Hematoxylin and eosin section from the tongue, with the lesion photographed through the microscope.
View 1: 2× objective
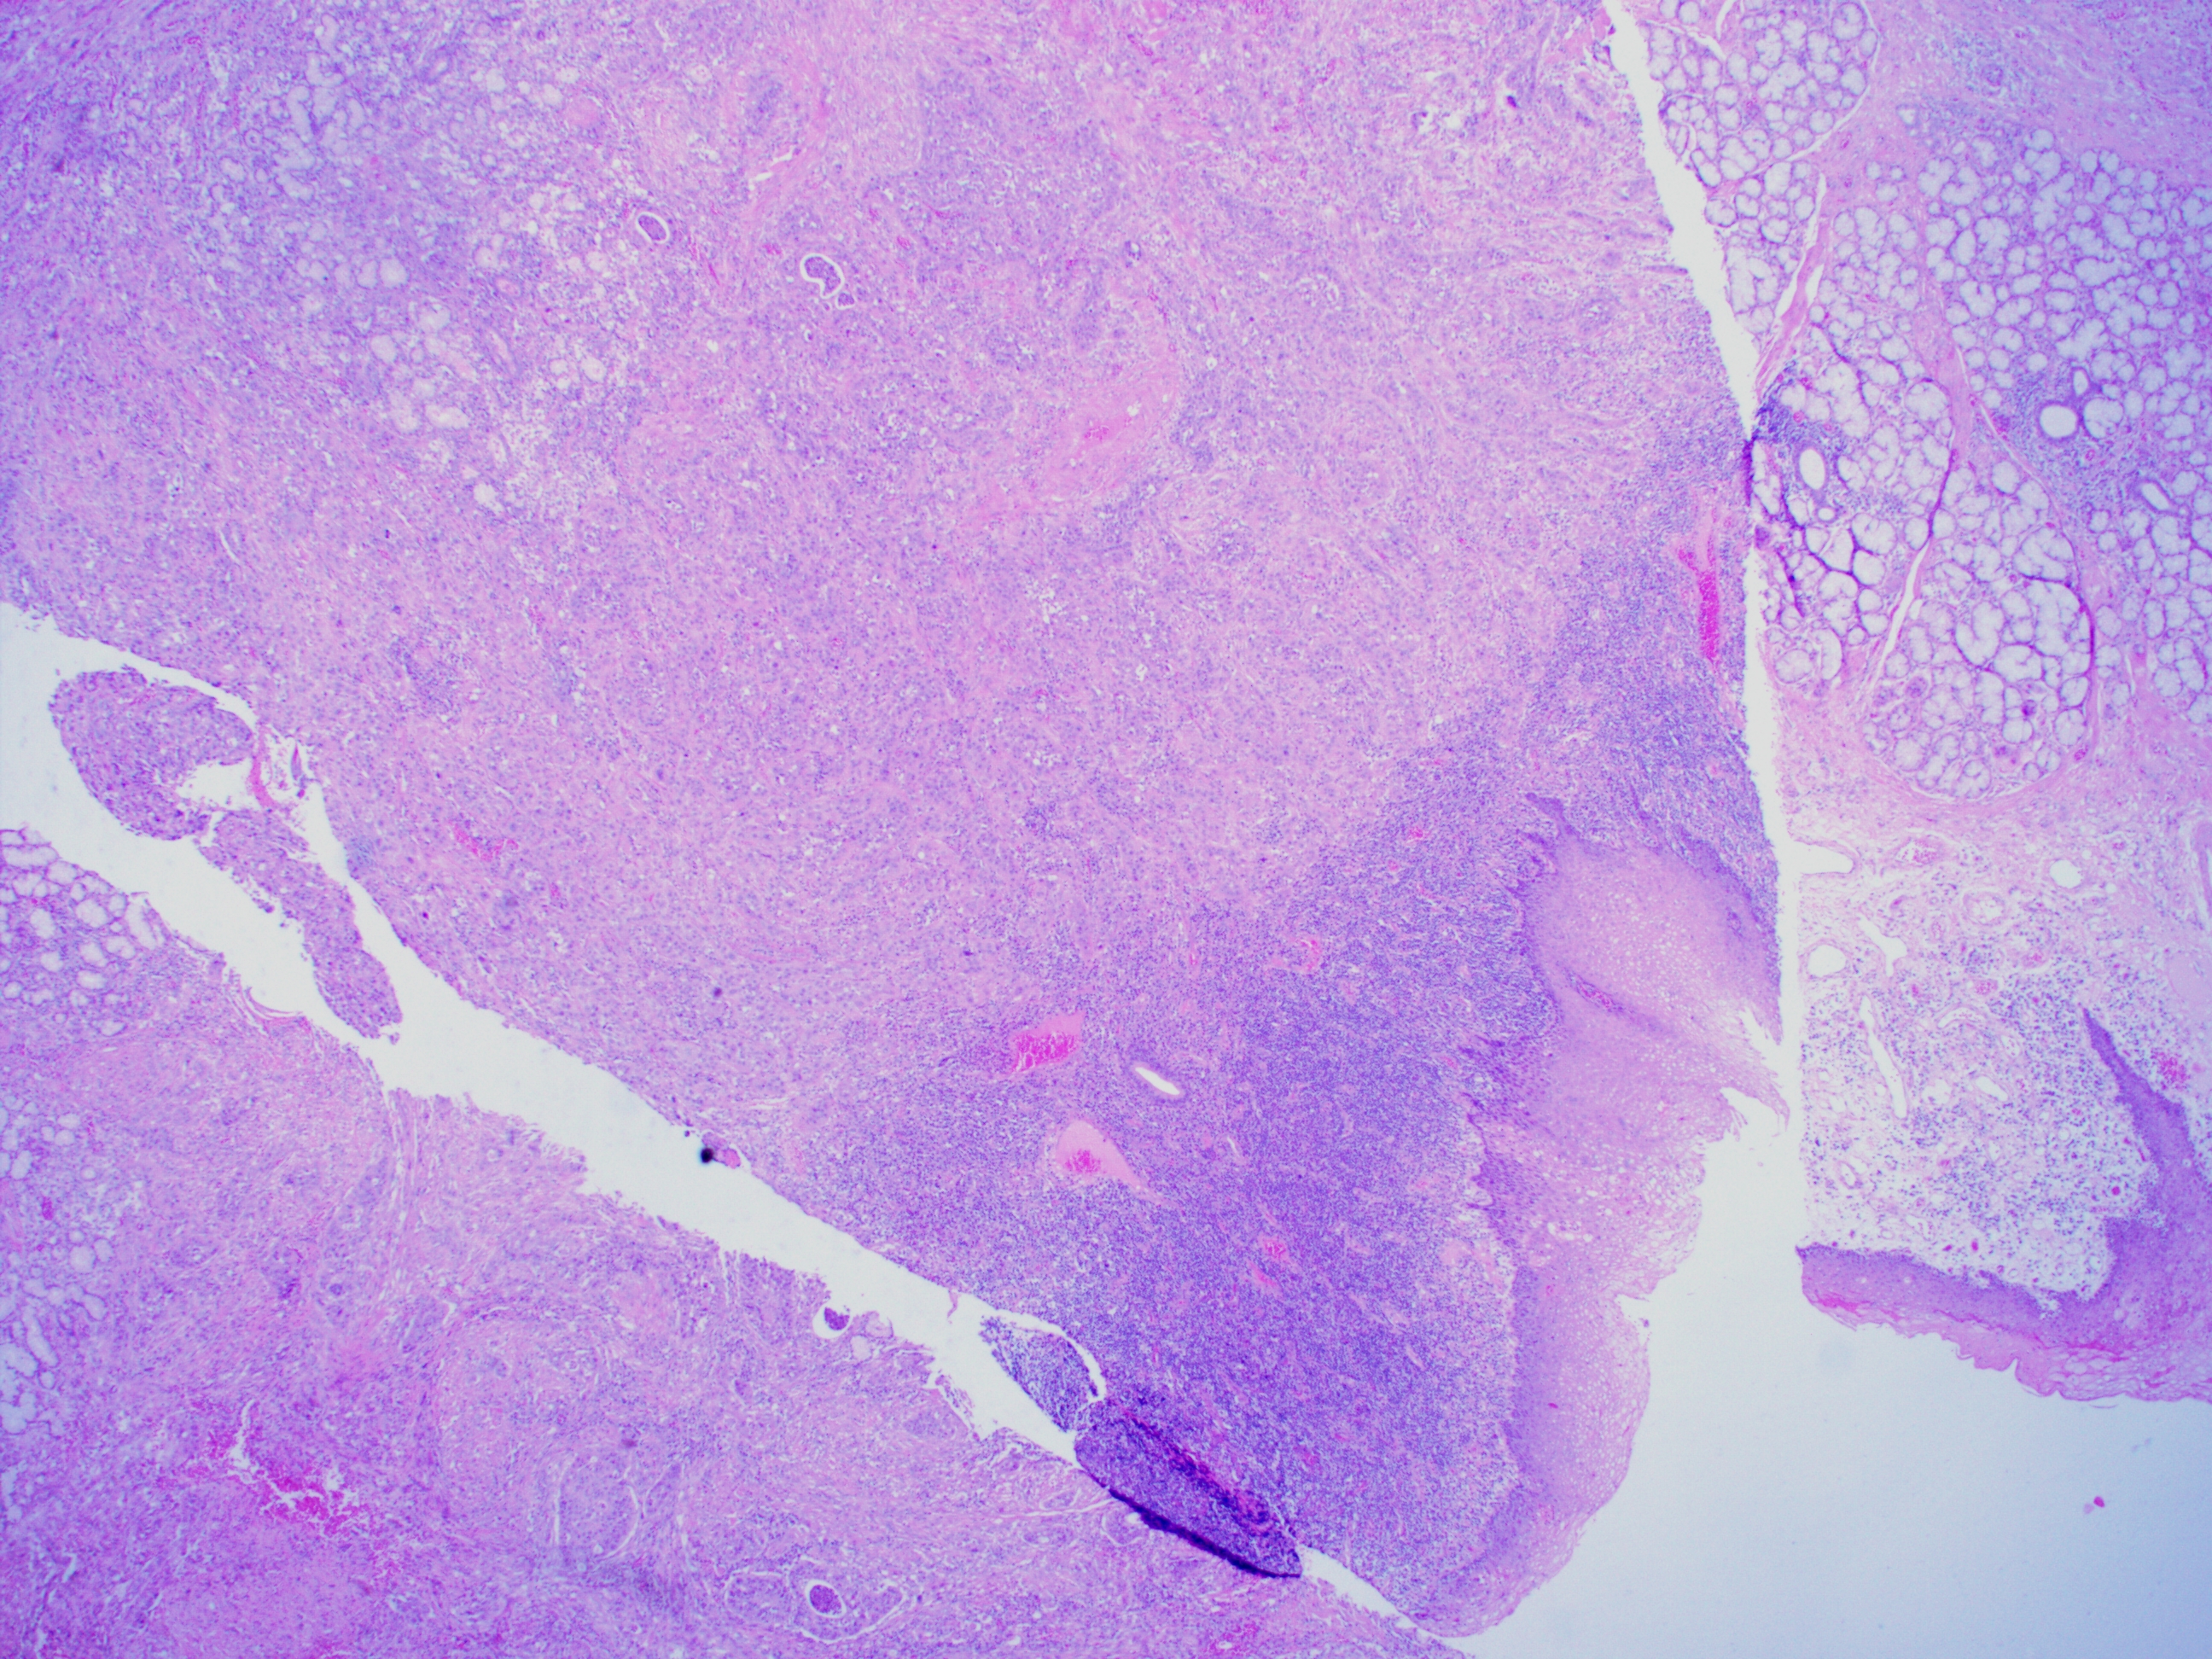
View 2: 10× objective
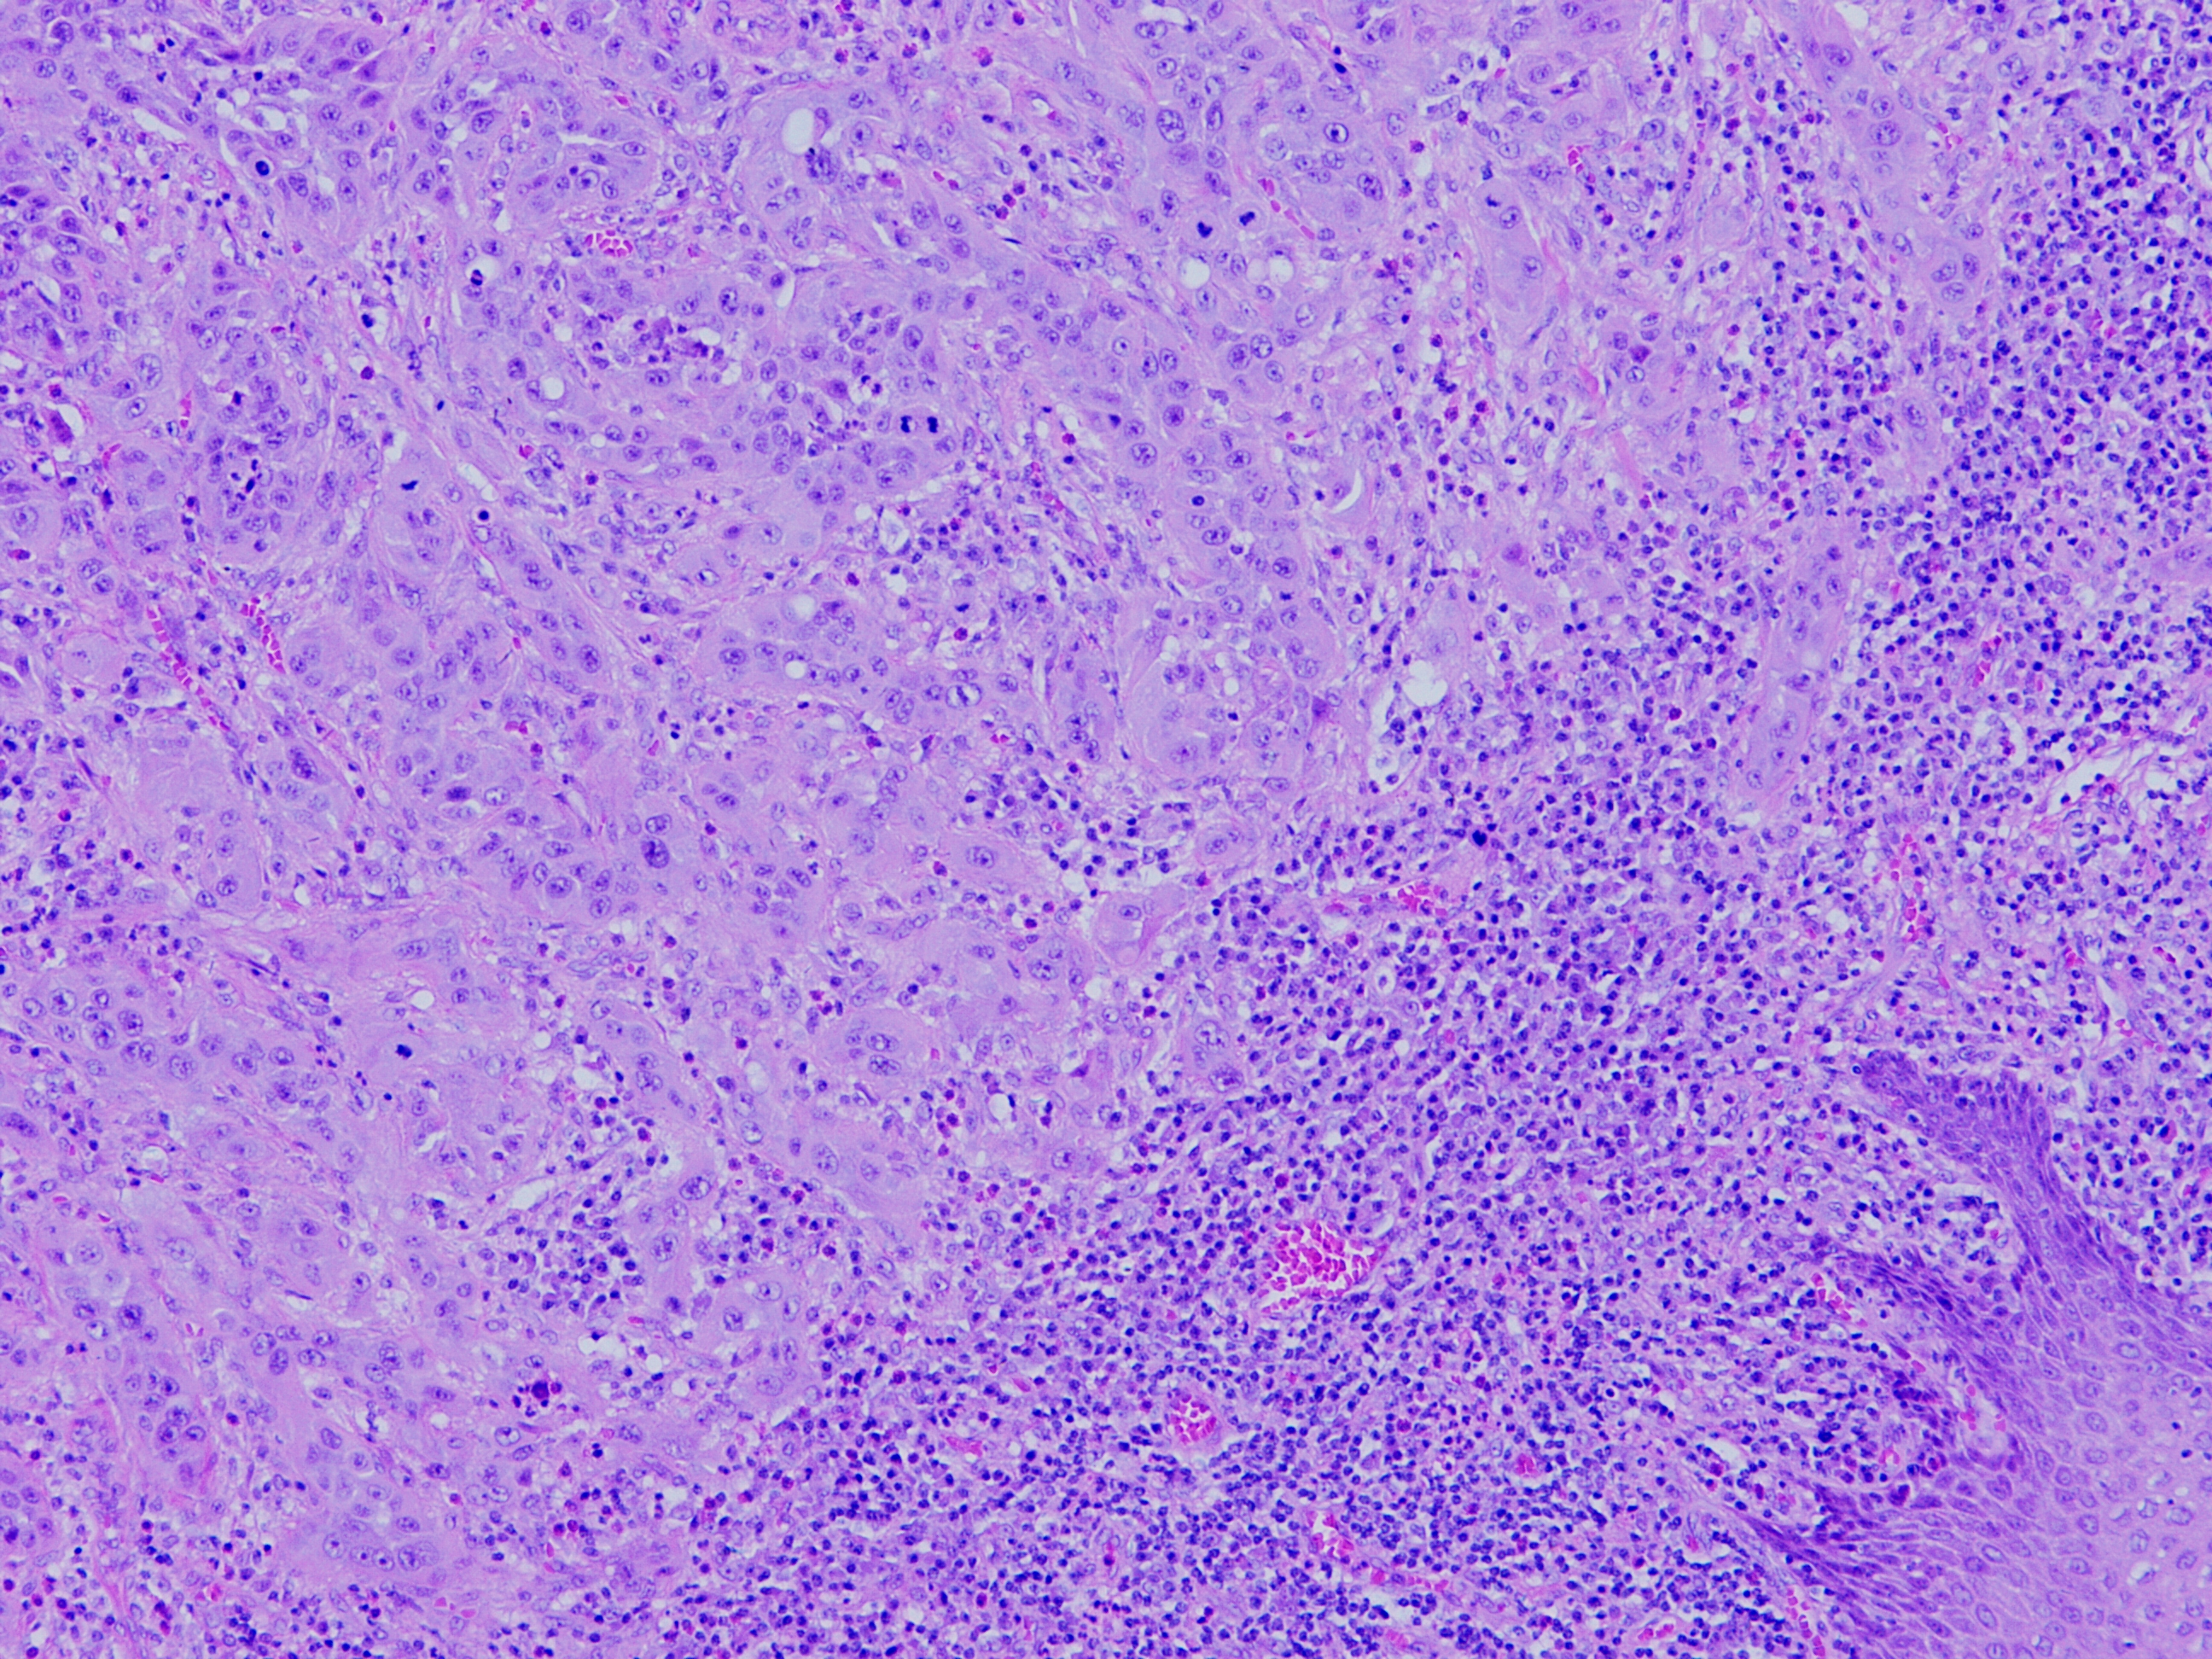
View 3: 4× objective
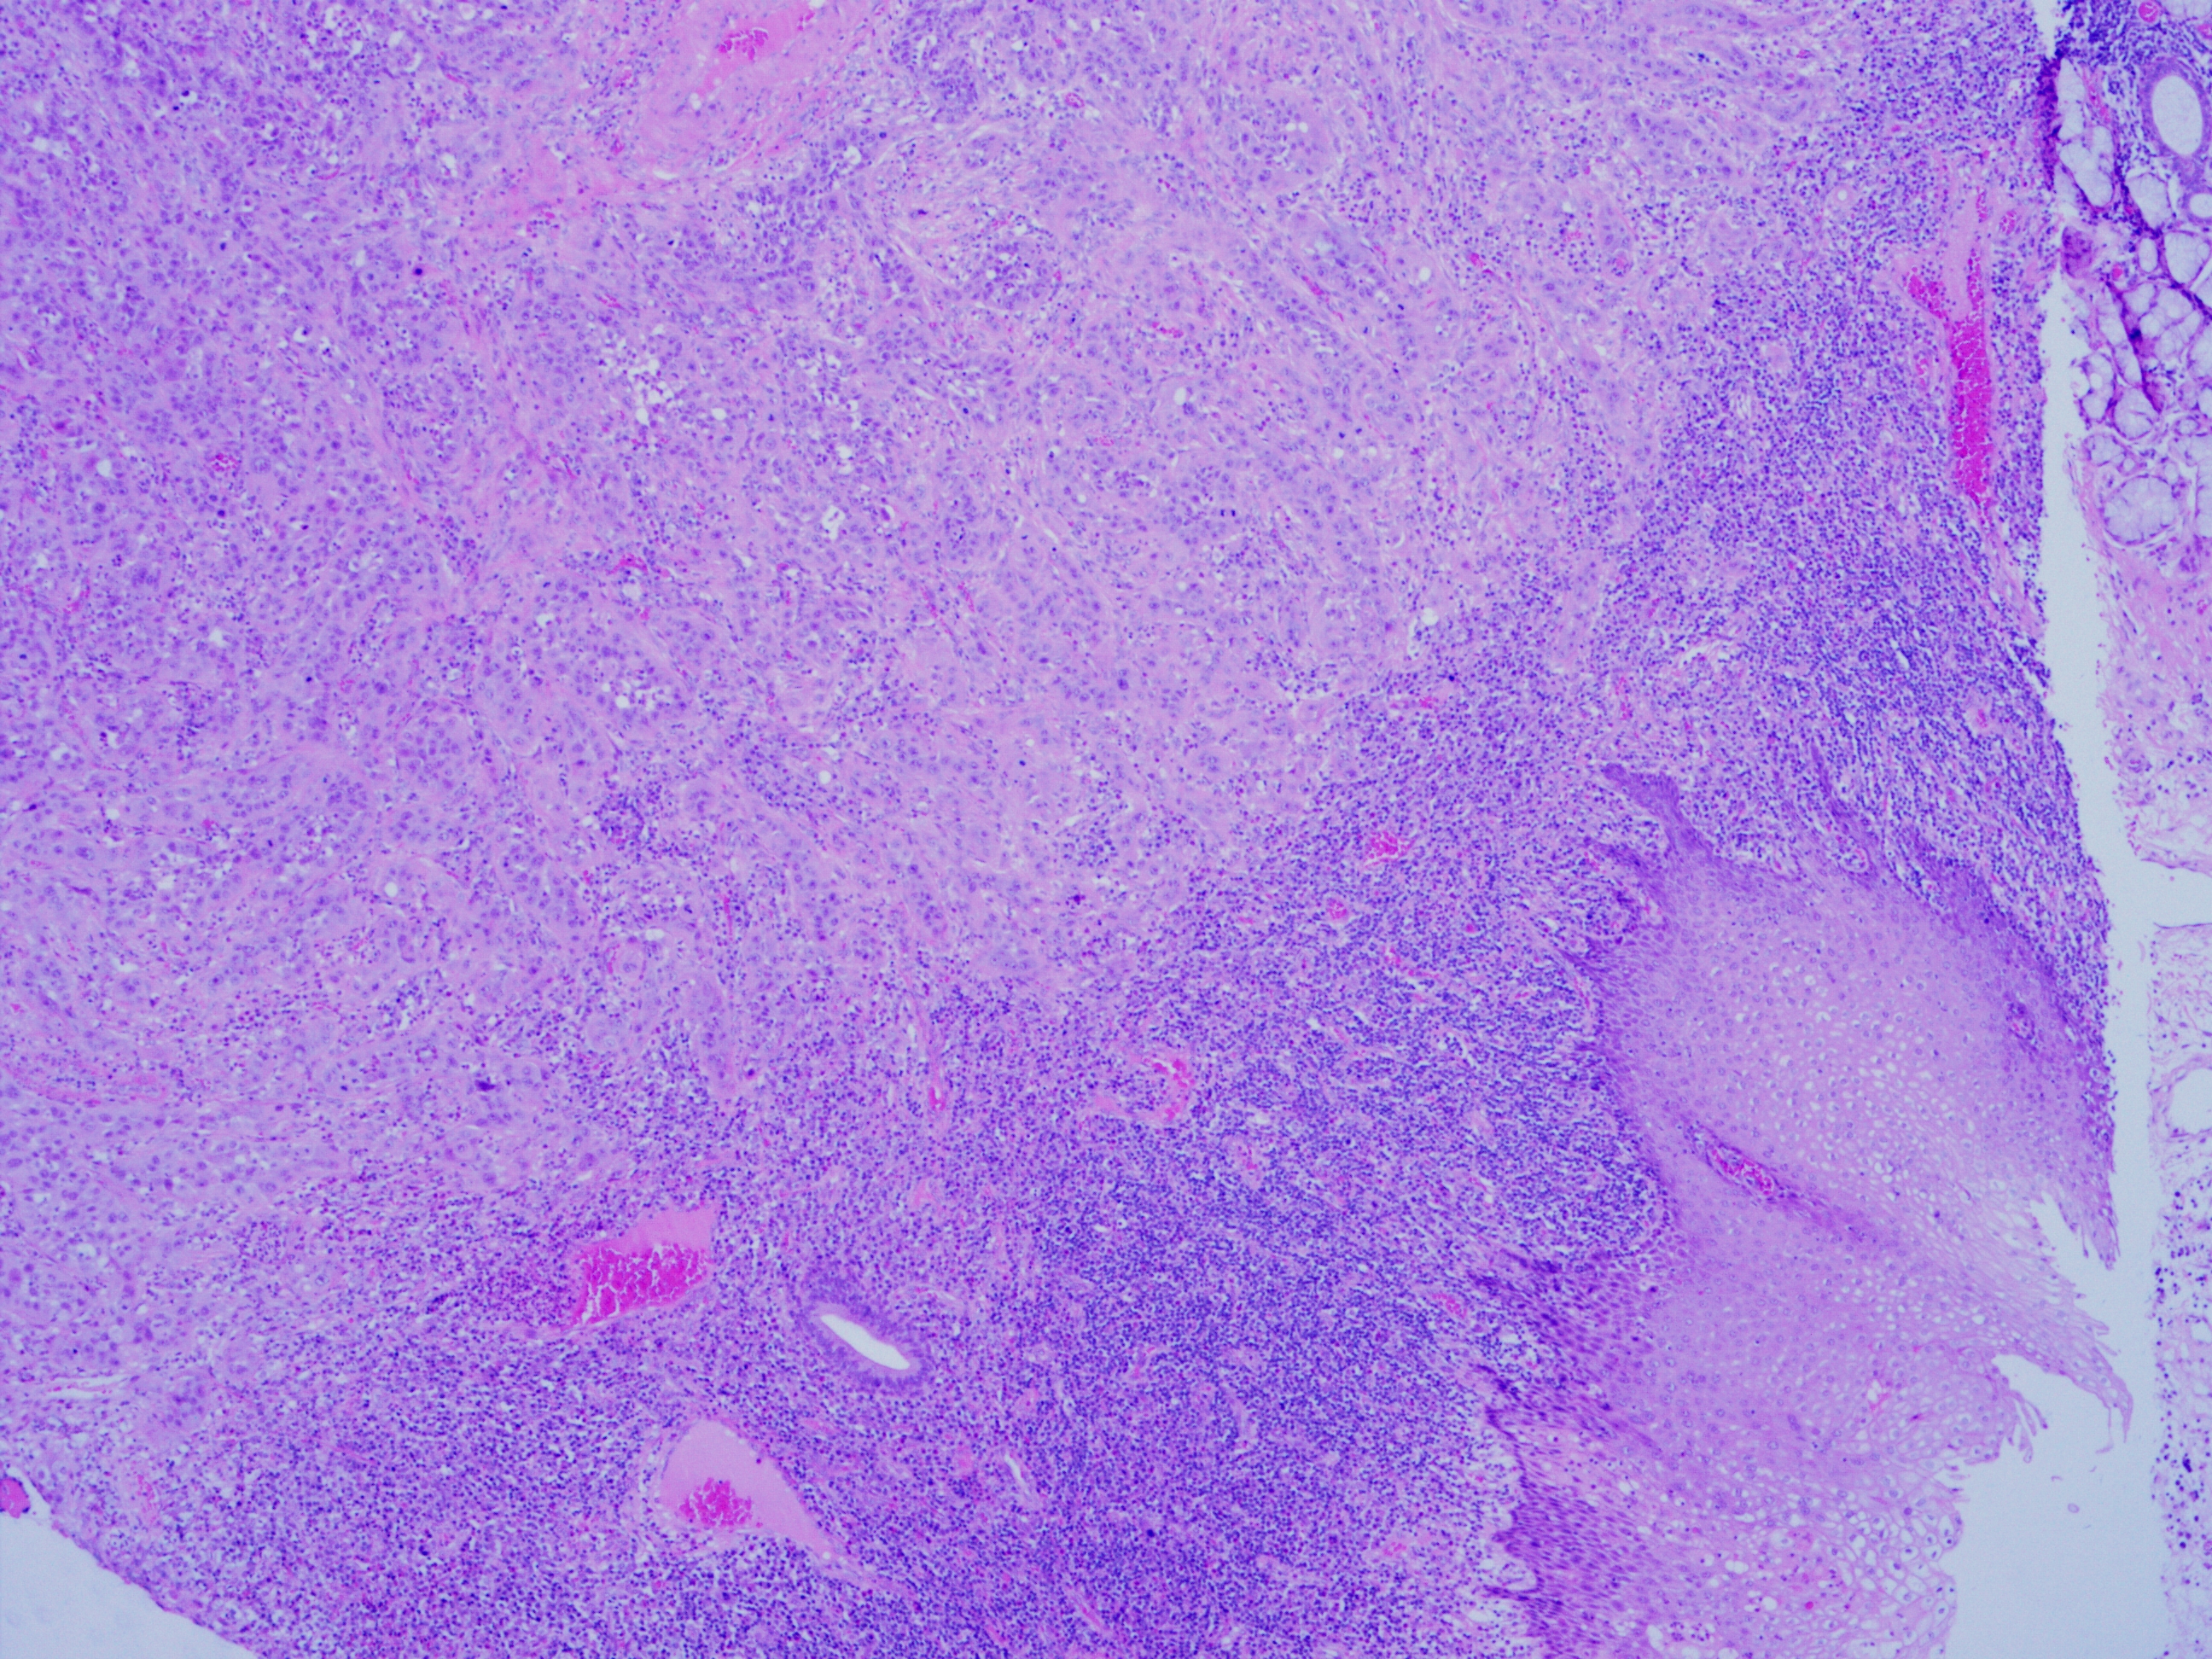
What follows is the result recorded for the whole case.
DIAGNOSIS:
Poorly differentiated oral squamous cell carcinoma.